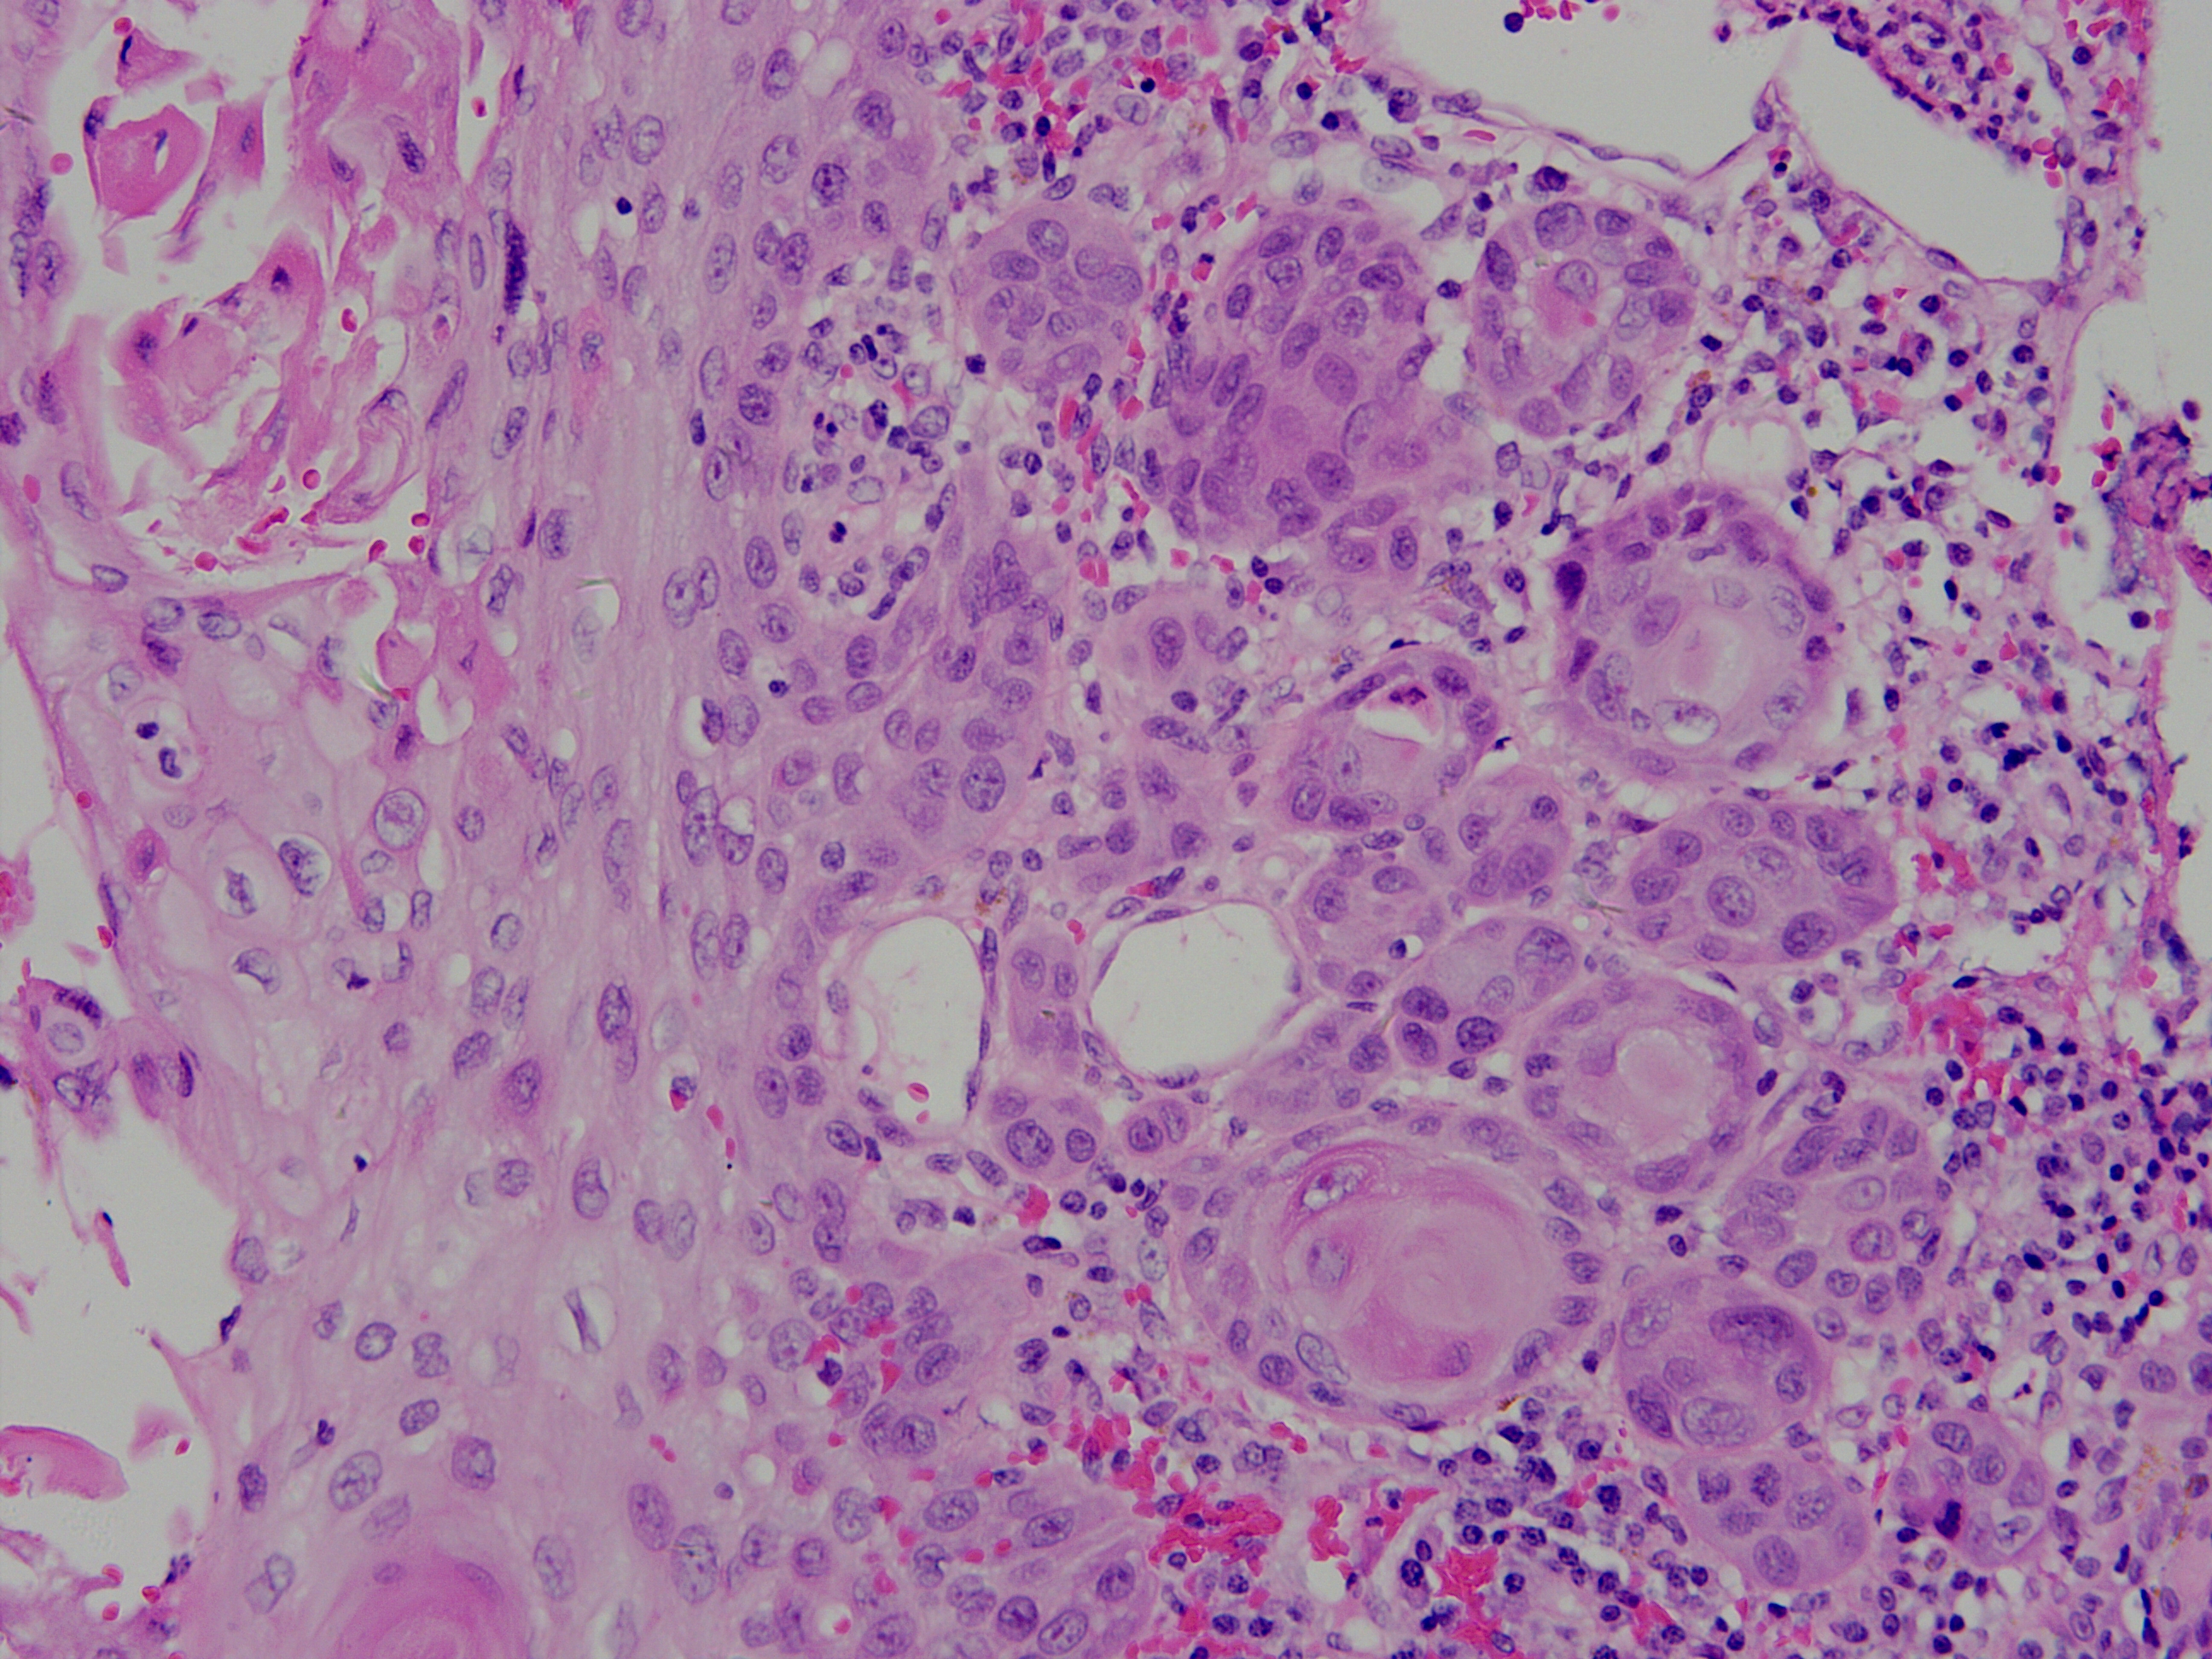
Image 1: H&E stain, ×200.
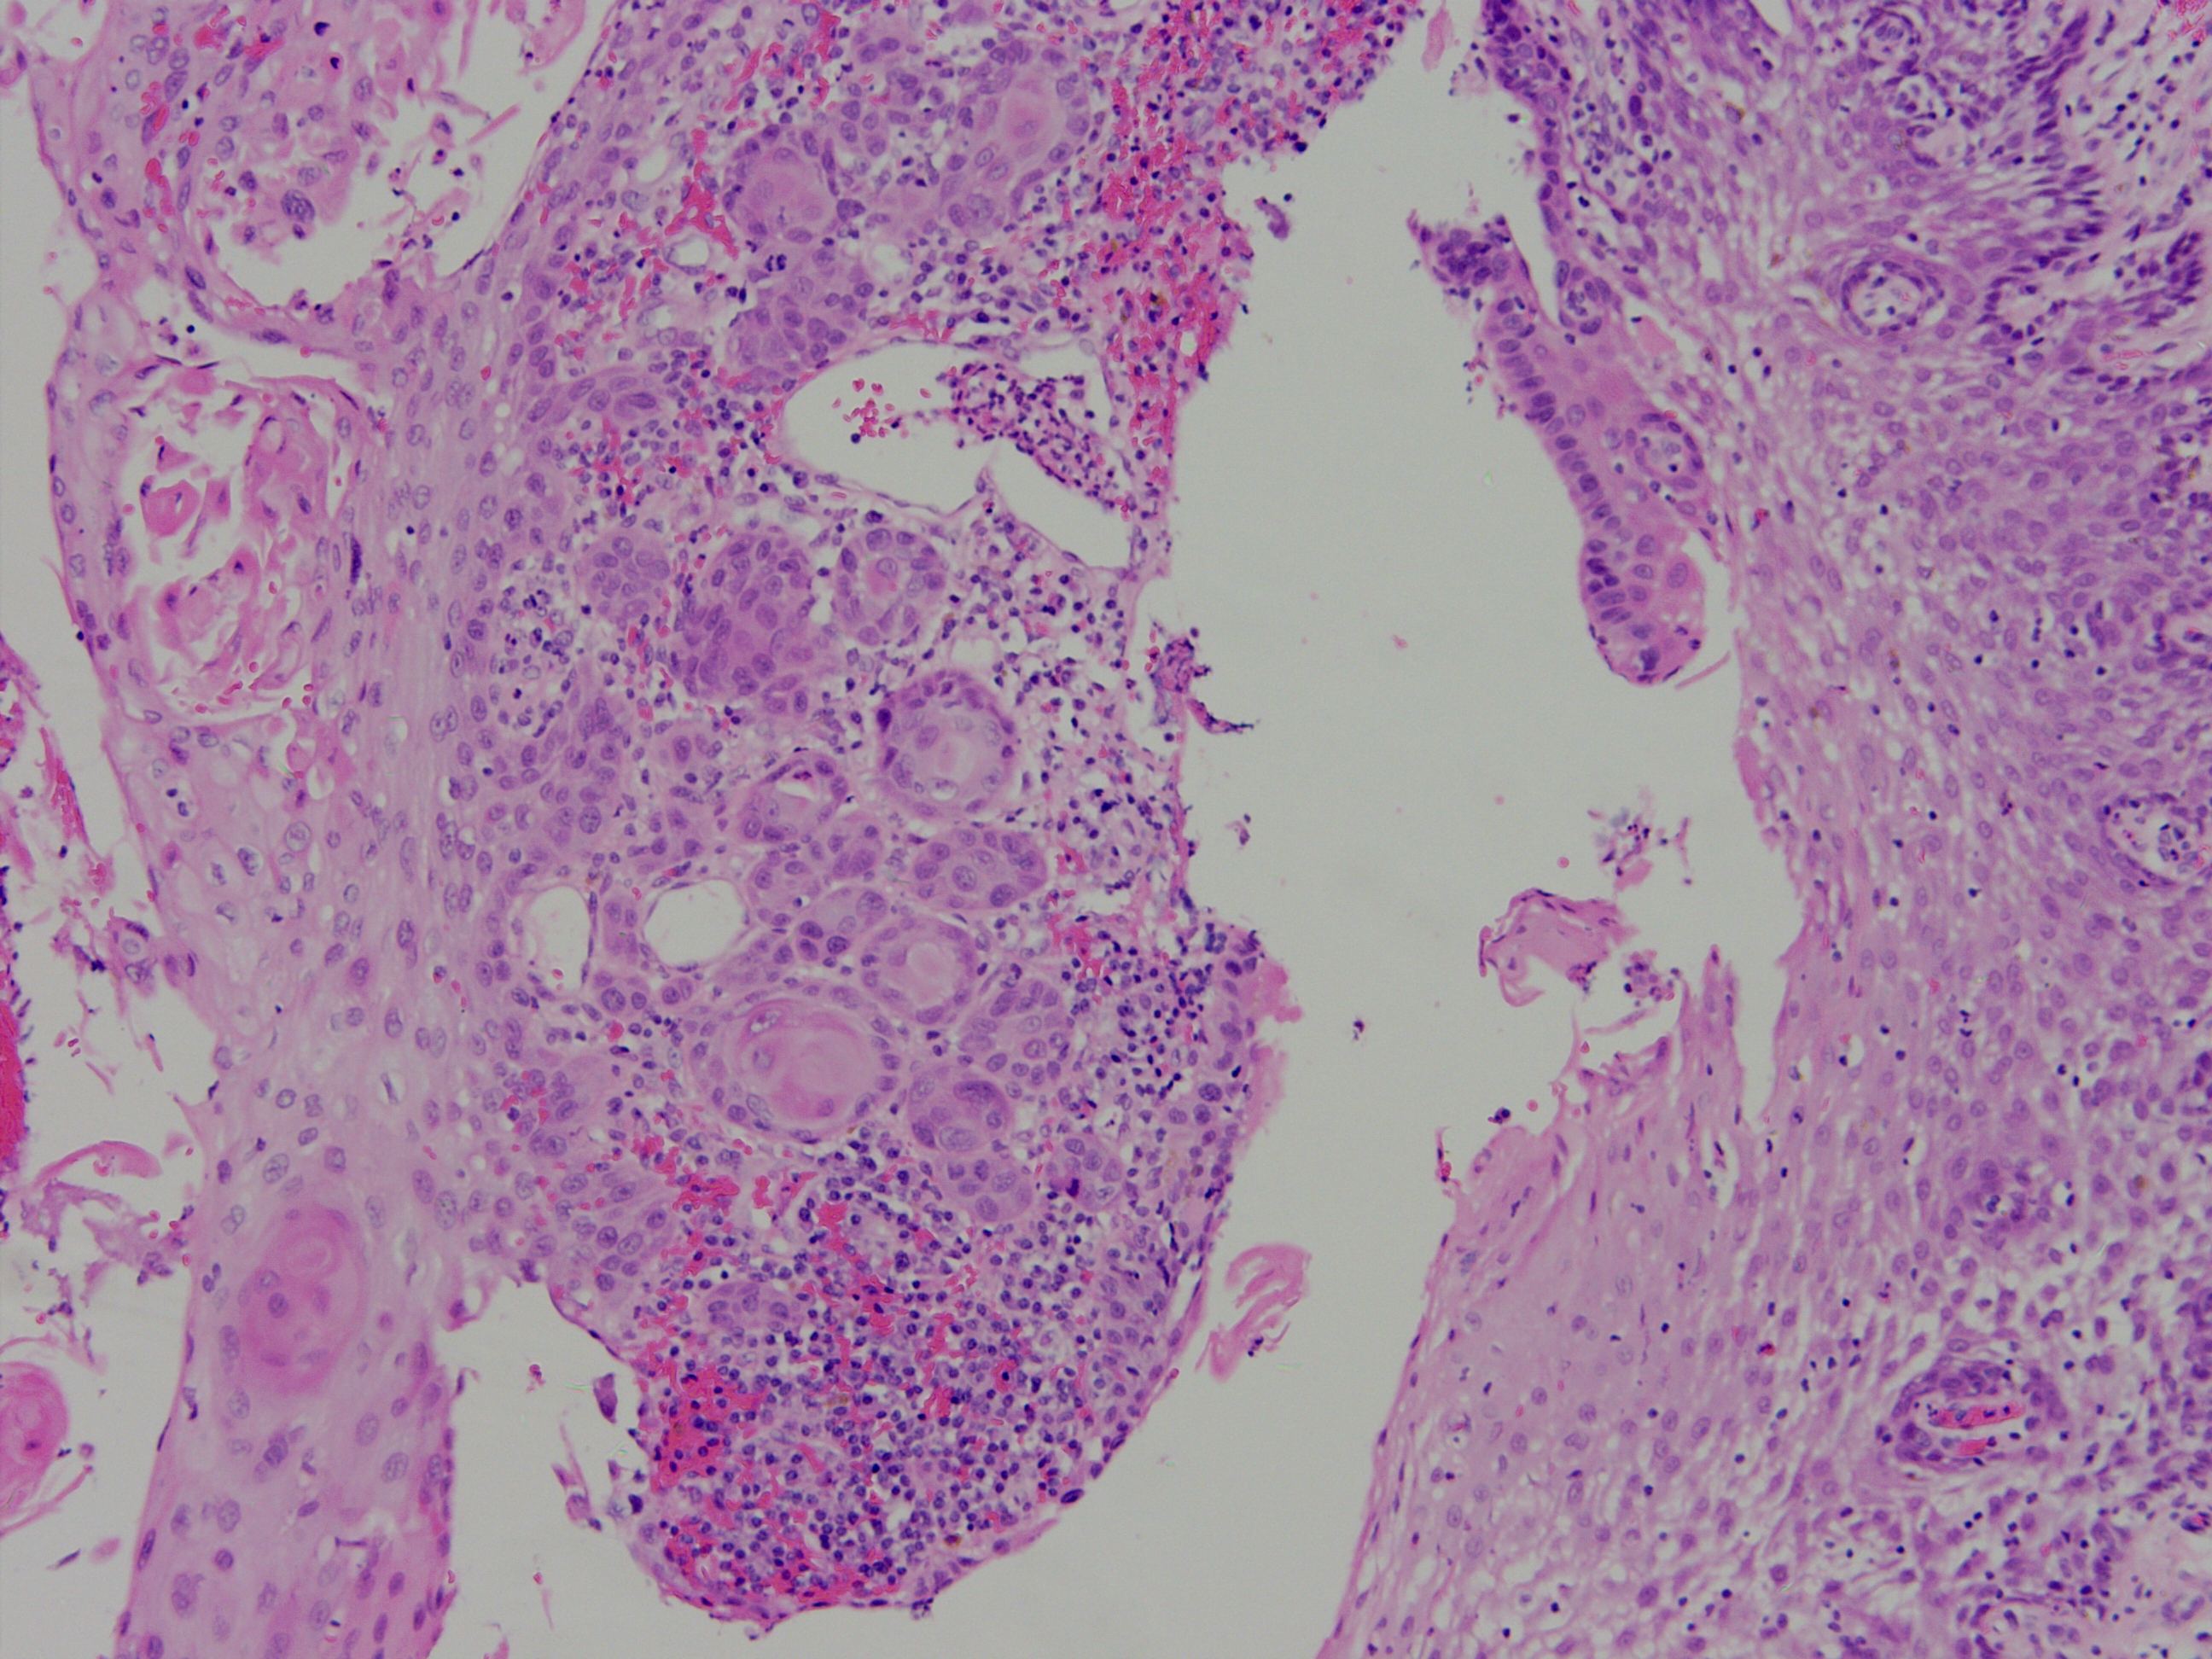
Image 2: H&E stain, ×100.
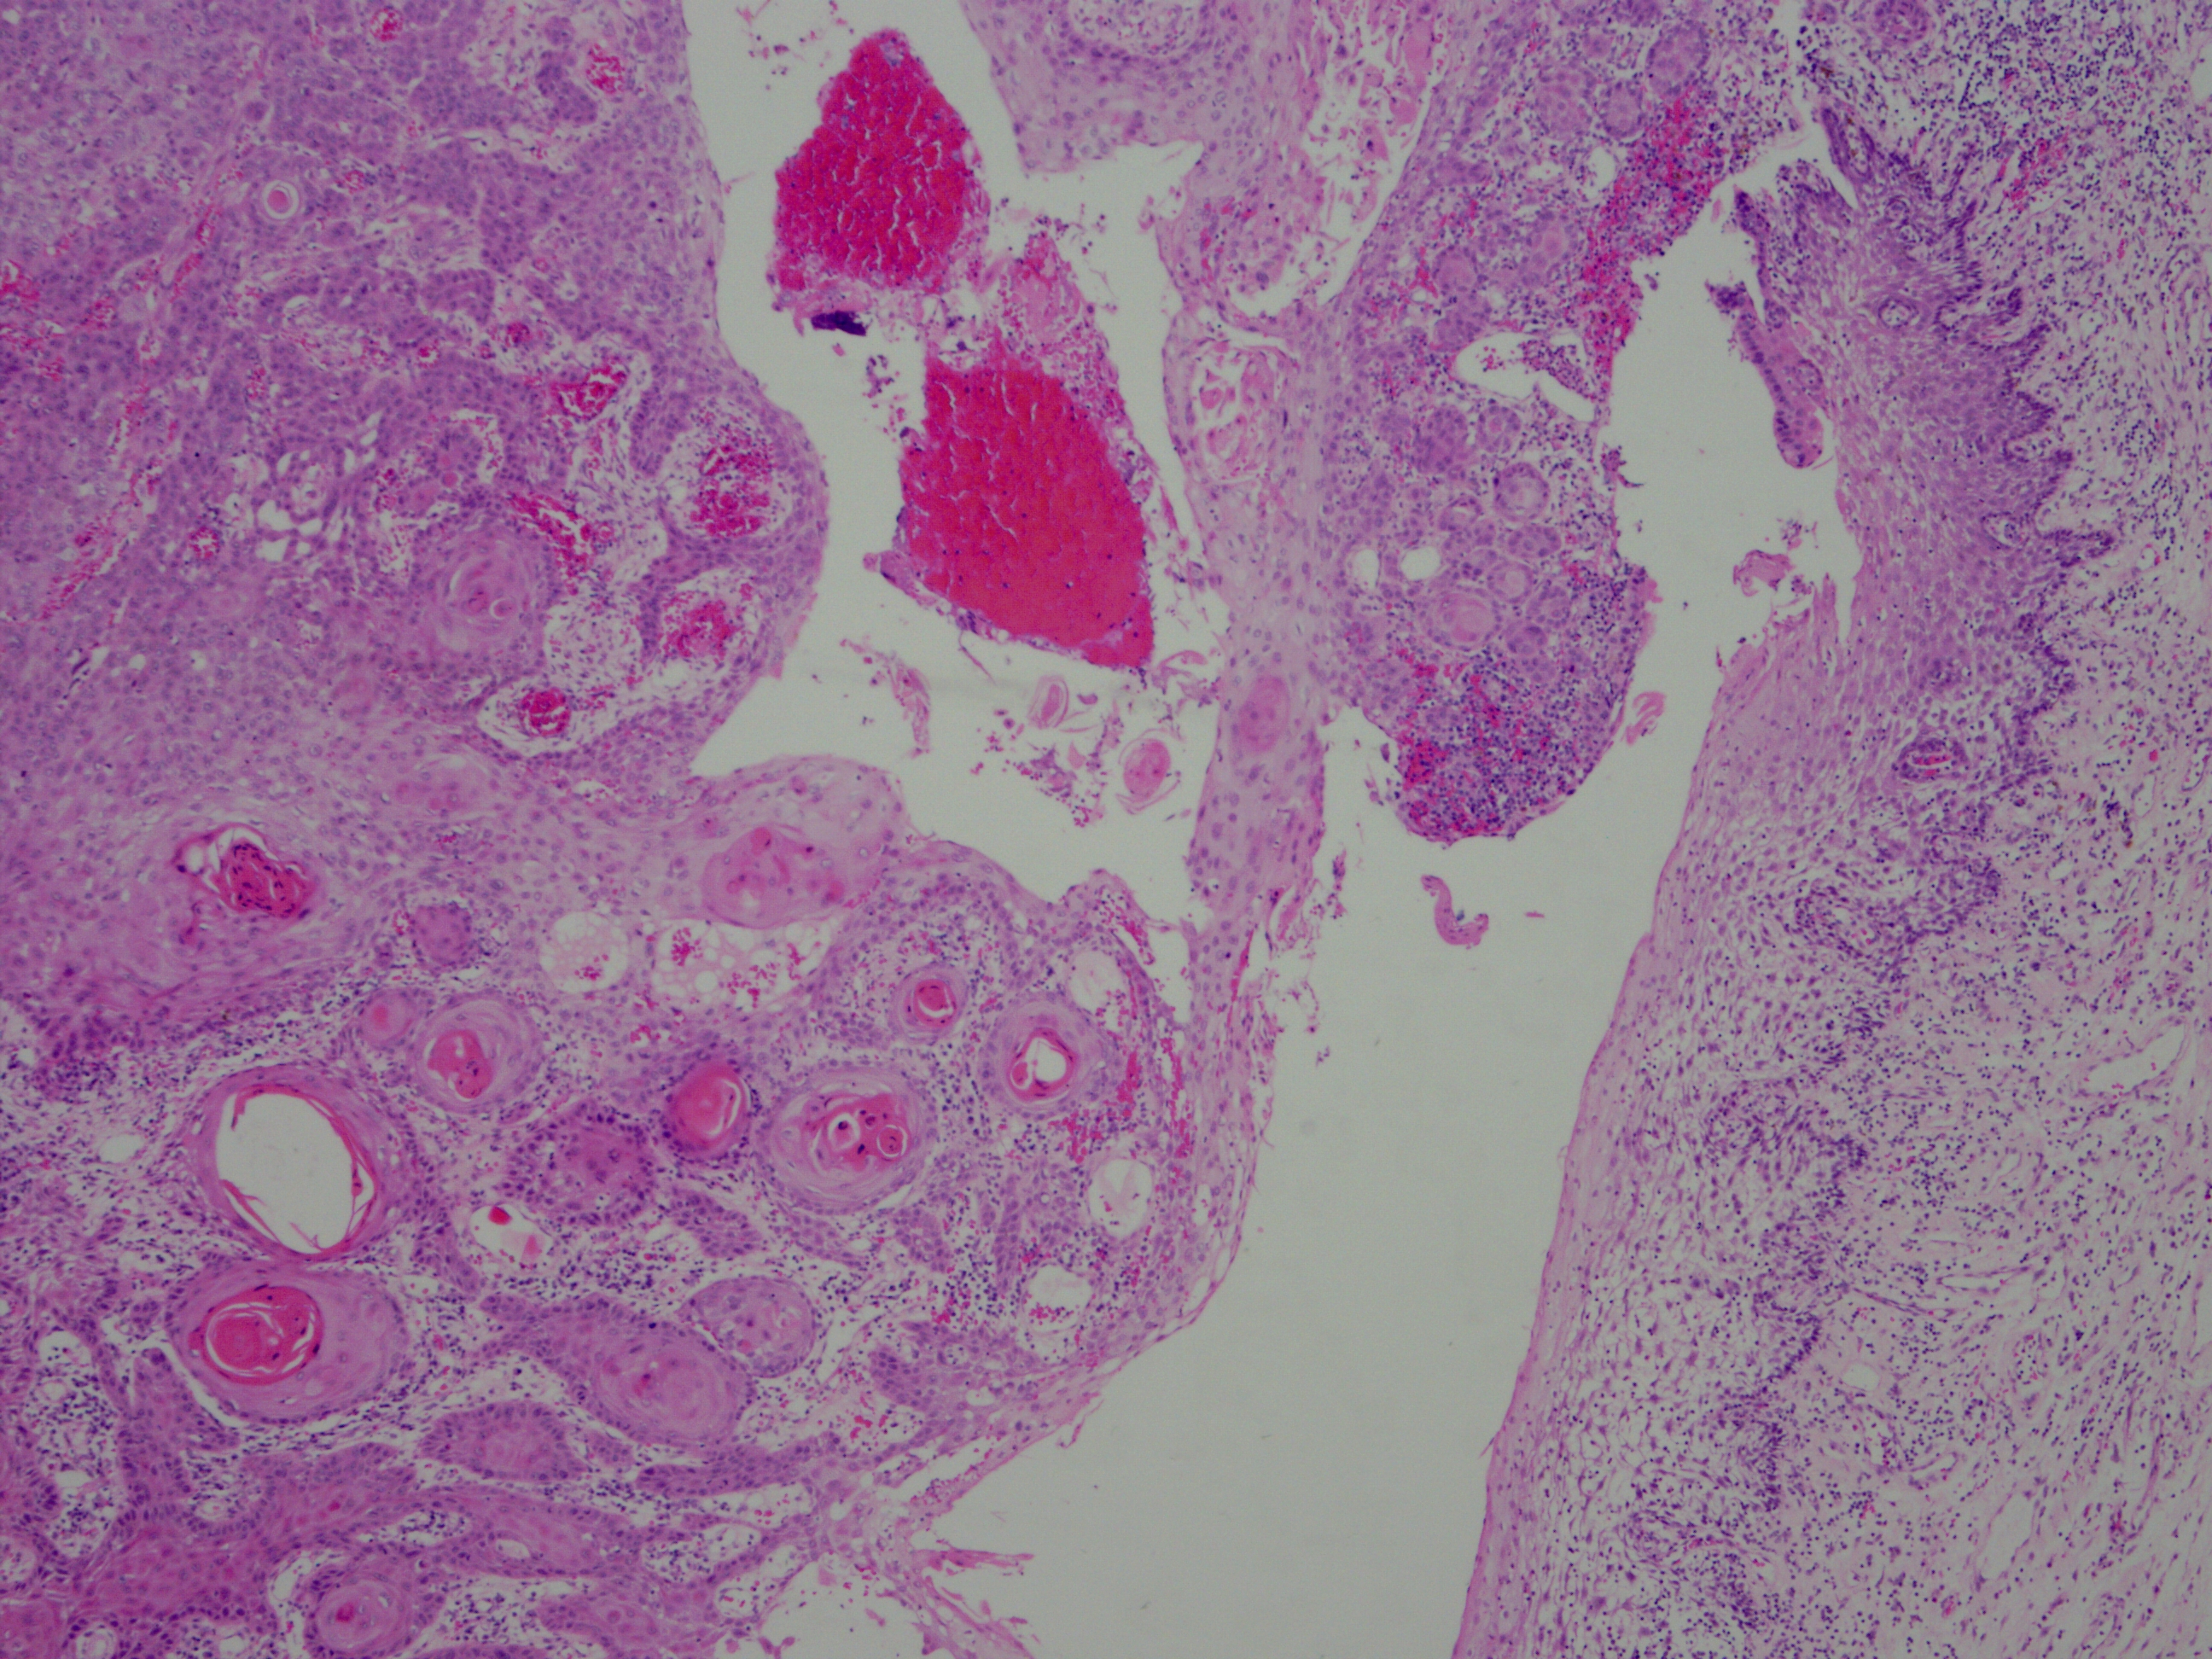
Image 3: H&E stain, ×40.
Formalin-fixed, paraffin-embedded tissue from the tongue, stained with H&E; three microscope photos from the lesion.
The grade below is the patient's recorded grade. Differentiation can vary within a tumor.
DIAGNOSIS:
Oral squamous cell carcinoma, moderately differentiated.